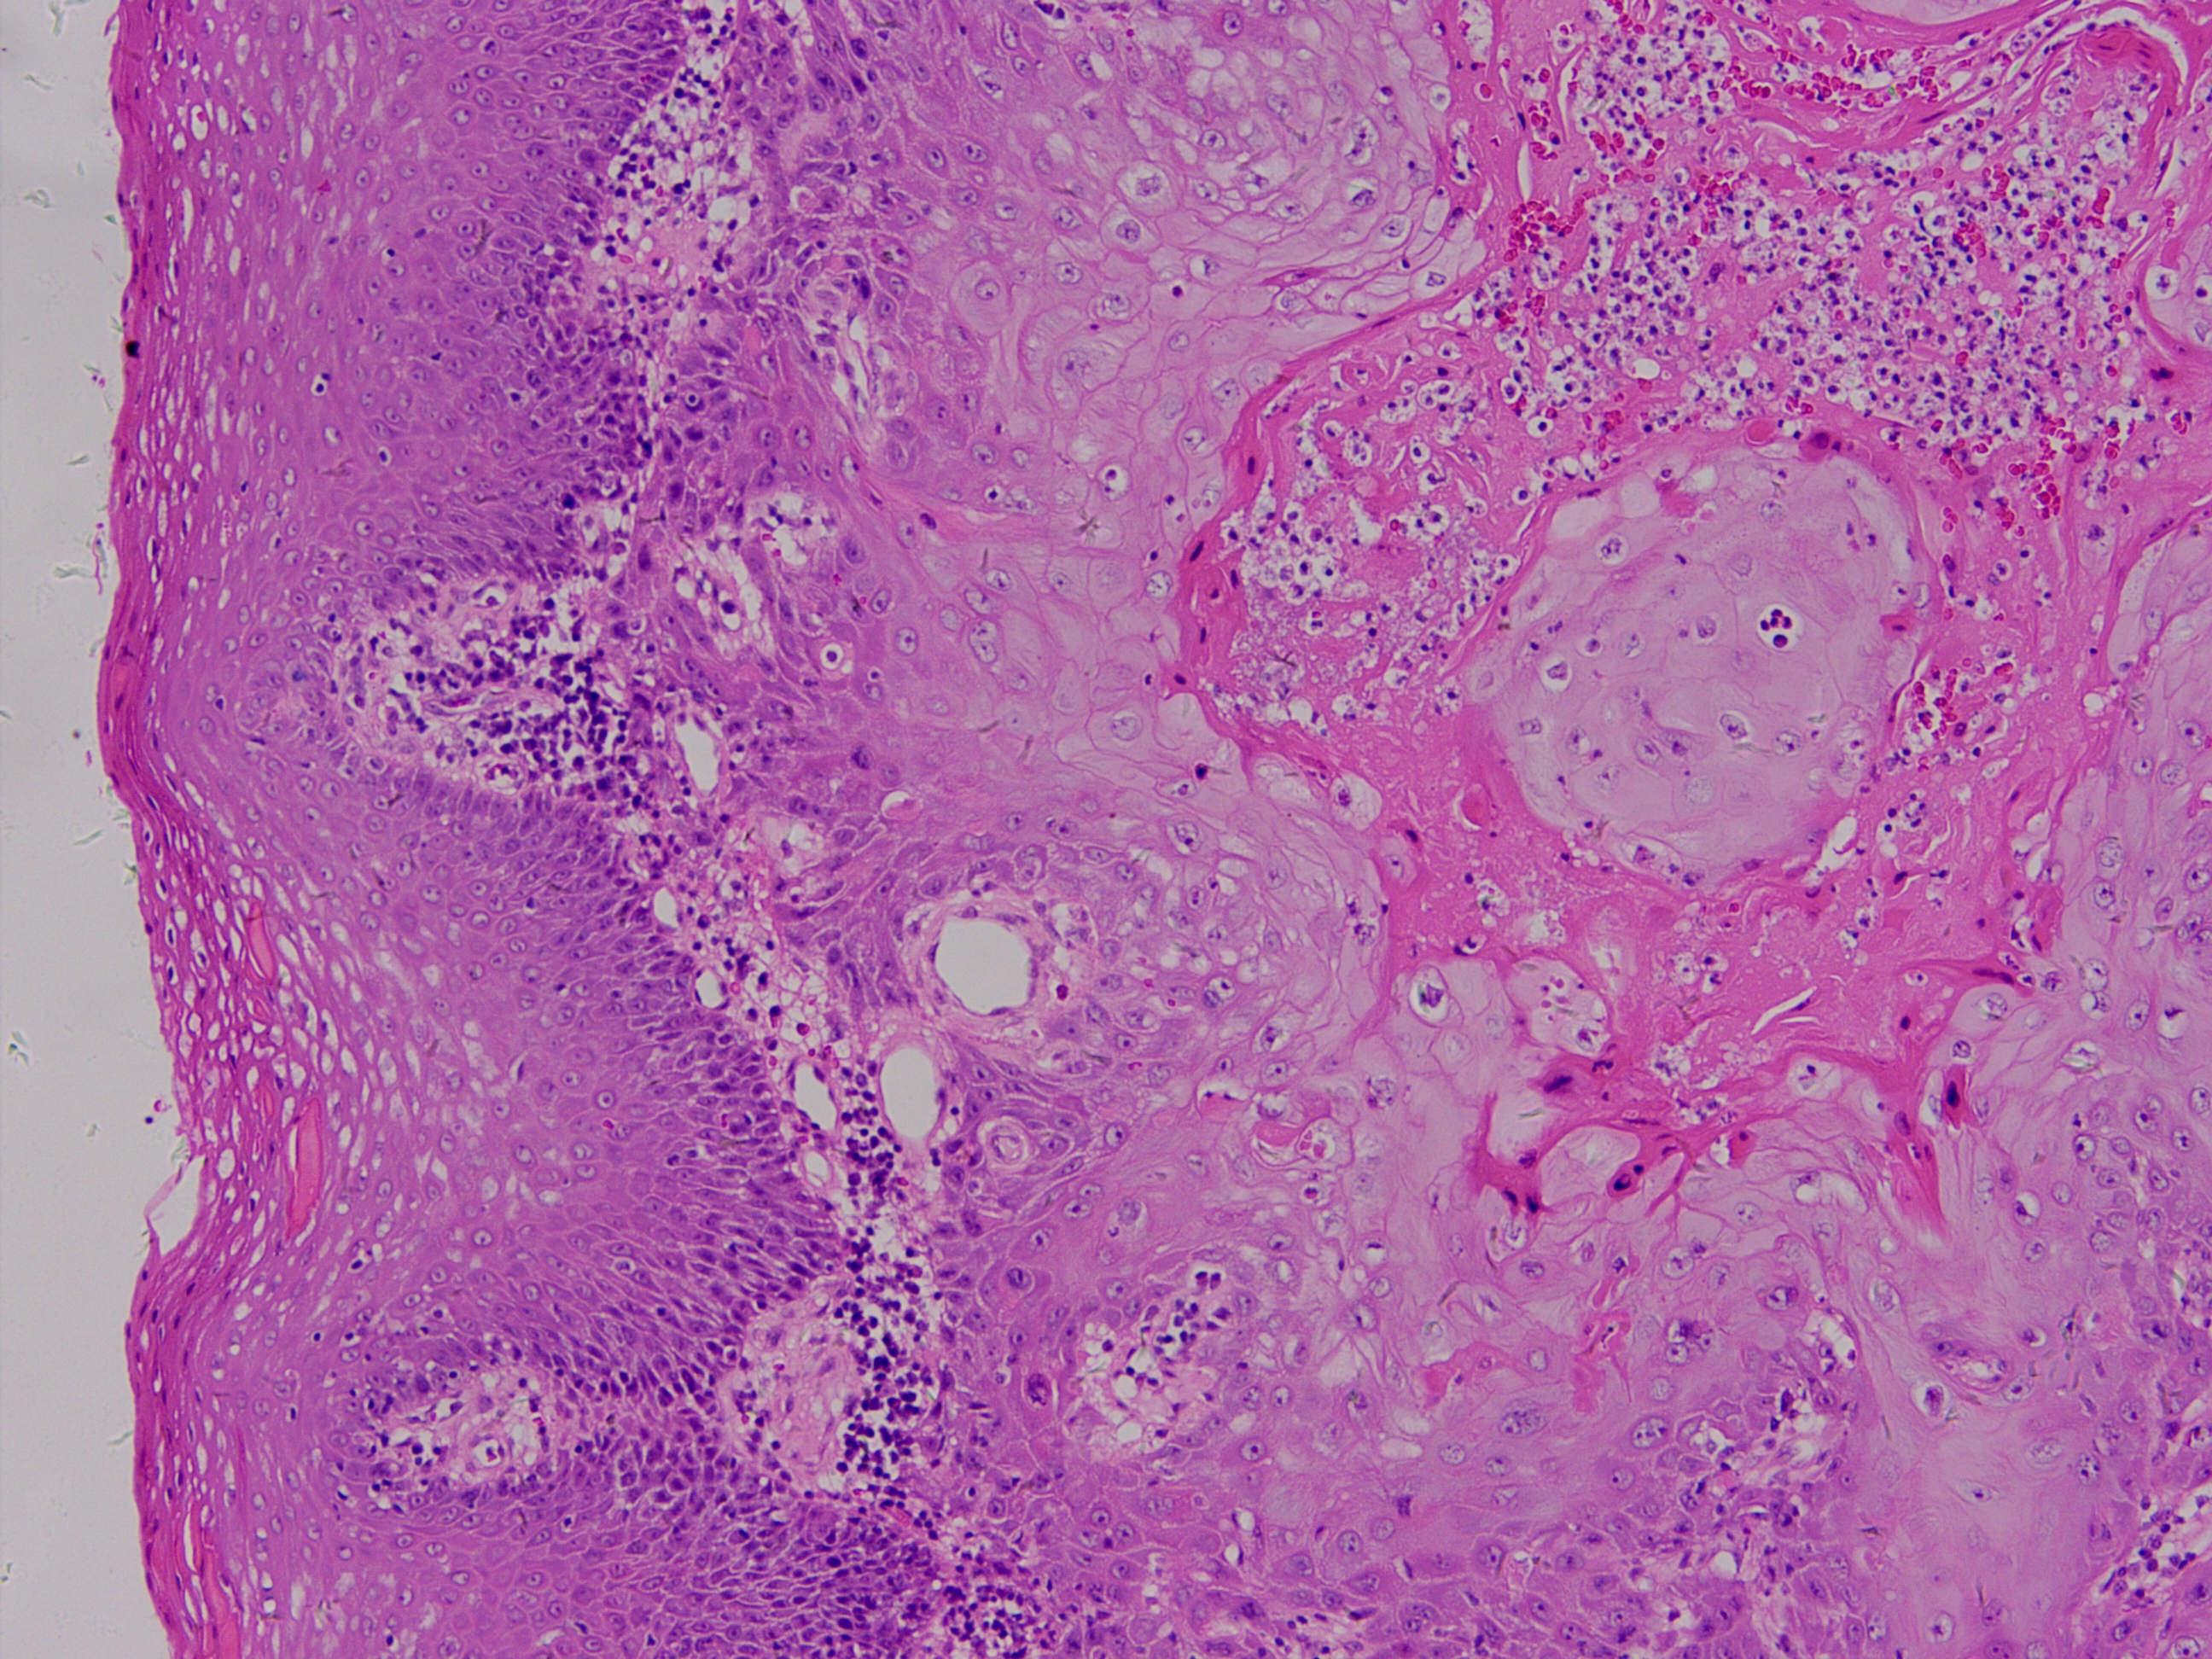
View 1: 10x objective.
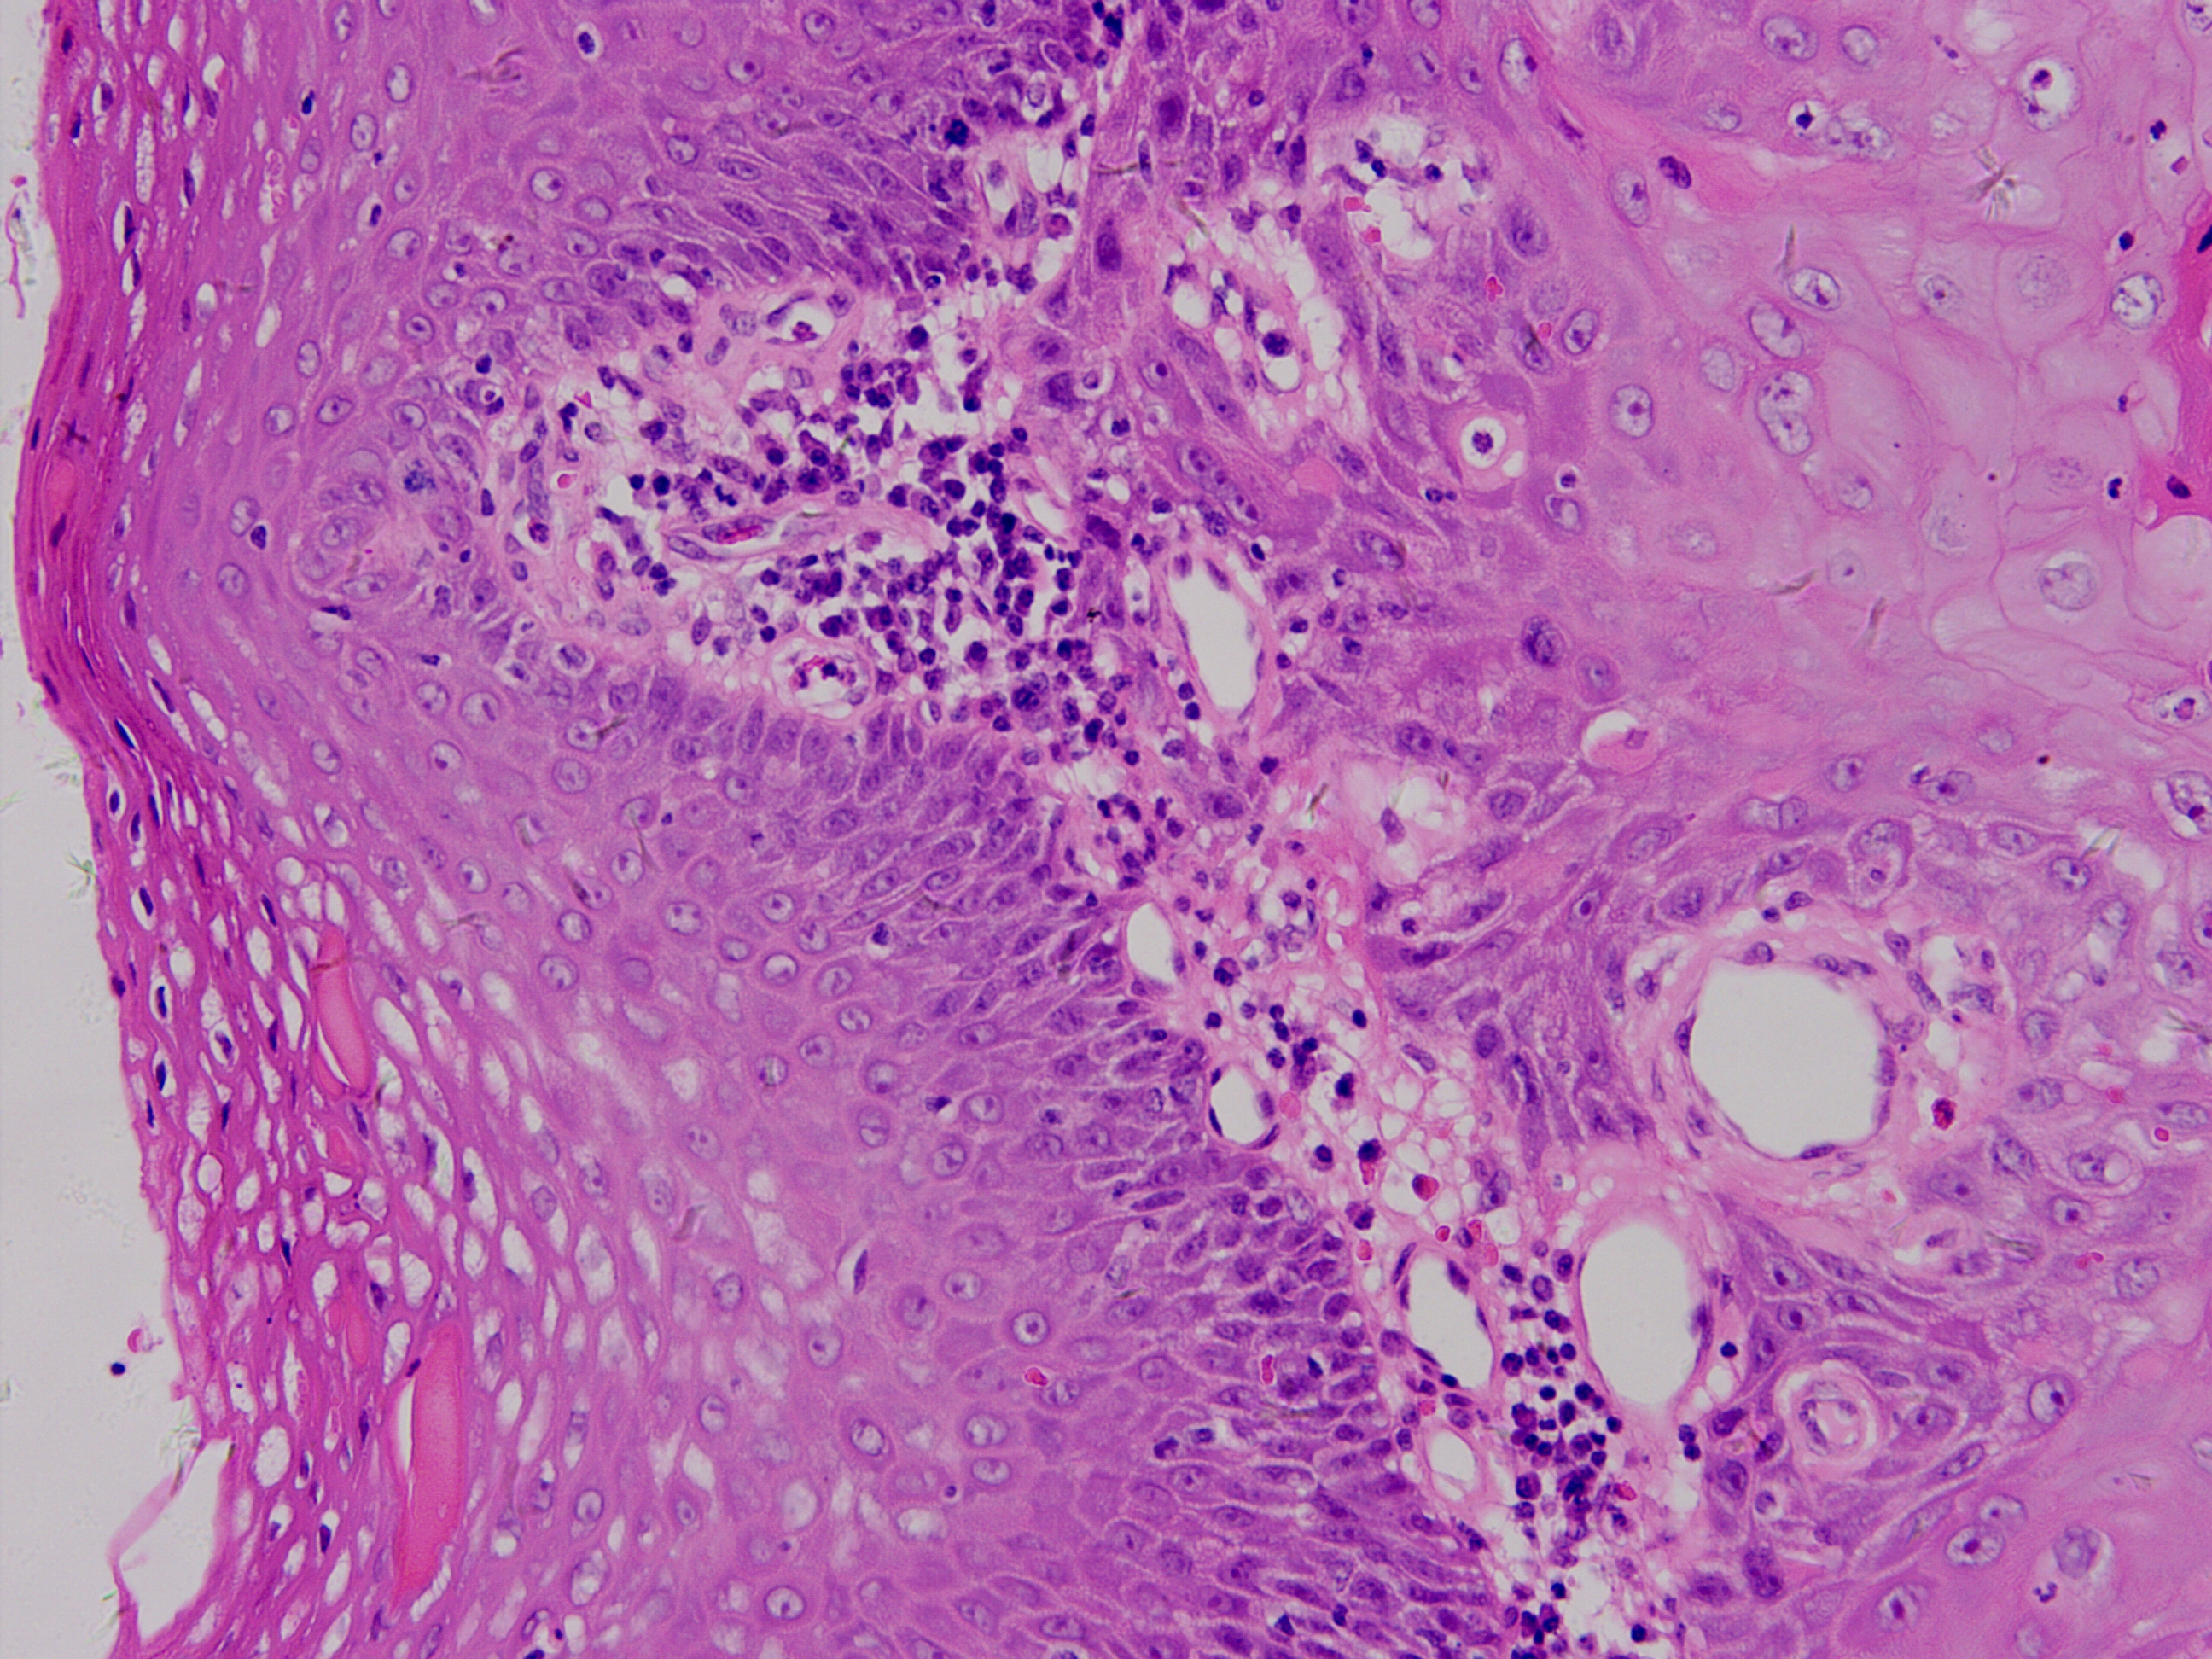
View 2: 20x objective.
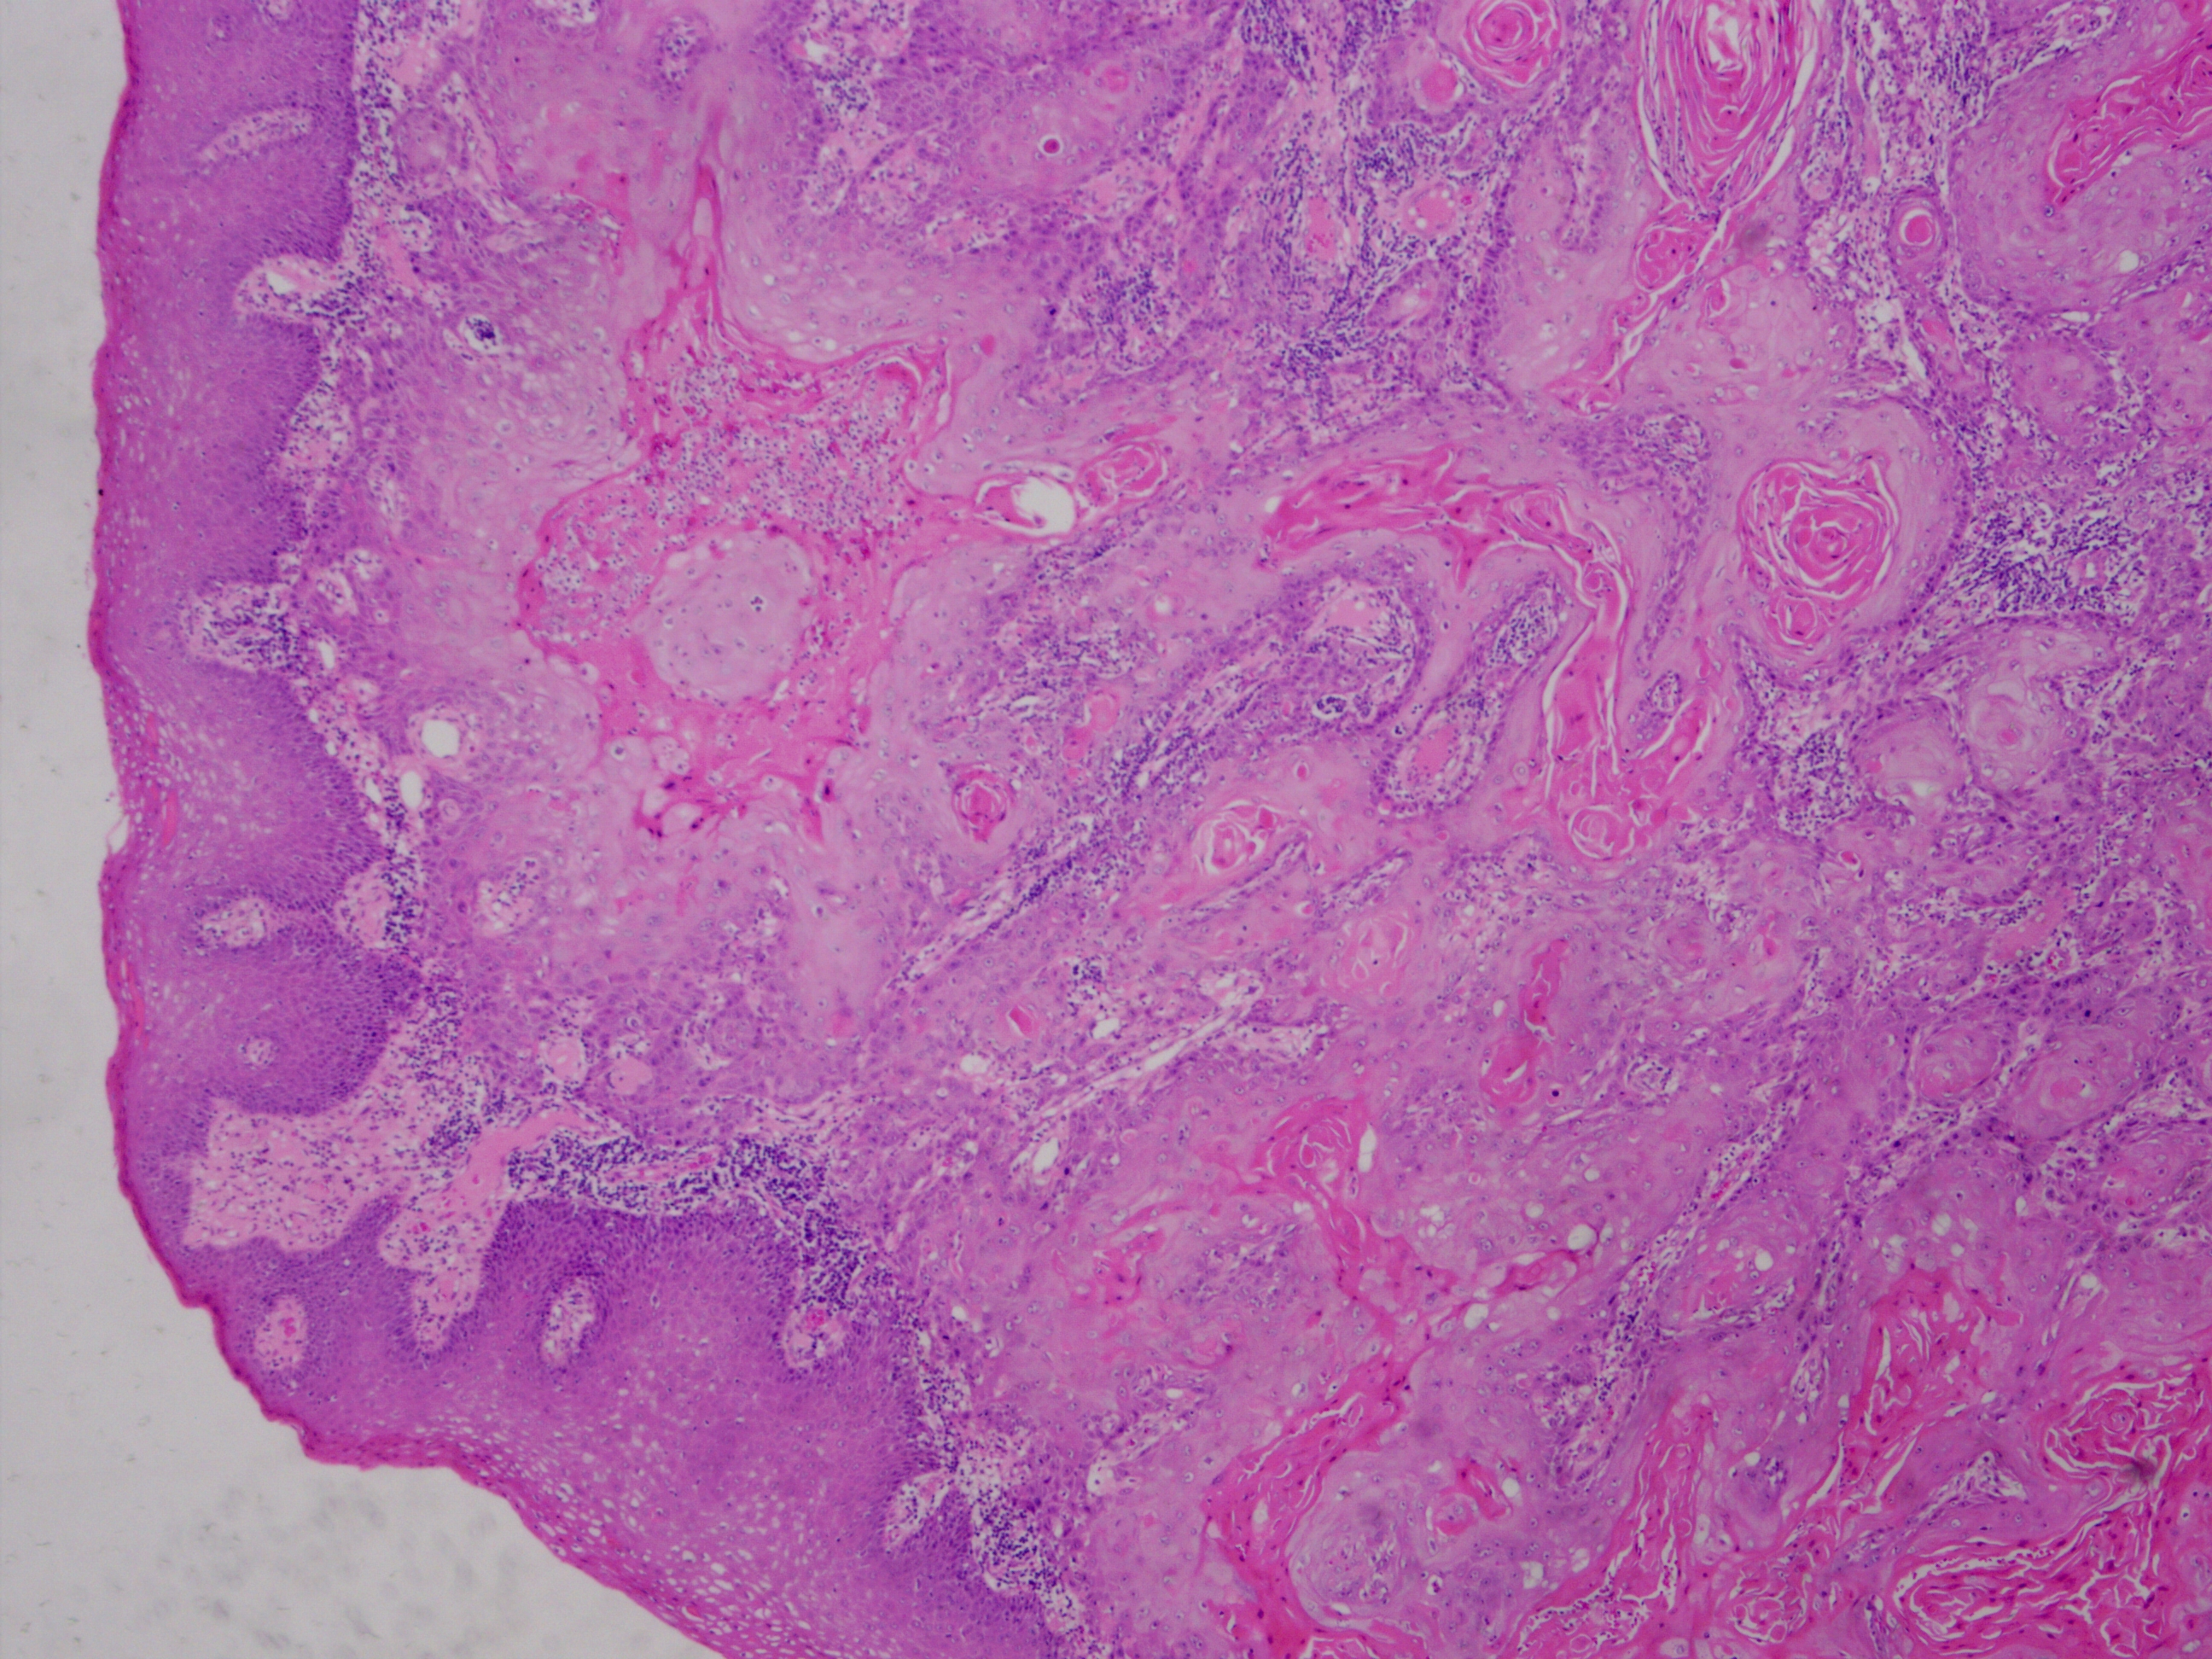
View 3: 4x objective.
Hematoxylin and eosin section from the tongue, with the lesion photographed through the microscope.
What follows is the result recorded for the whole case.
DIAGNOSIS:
Well differentiated oral squamous cell carcinoma.